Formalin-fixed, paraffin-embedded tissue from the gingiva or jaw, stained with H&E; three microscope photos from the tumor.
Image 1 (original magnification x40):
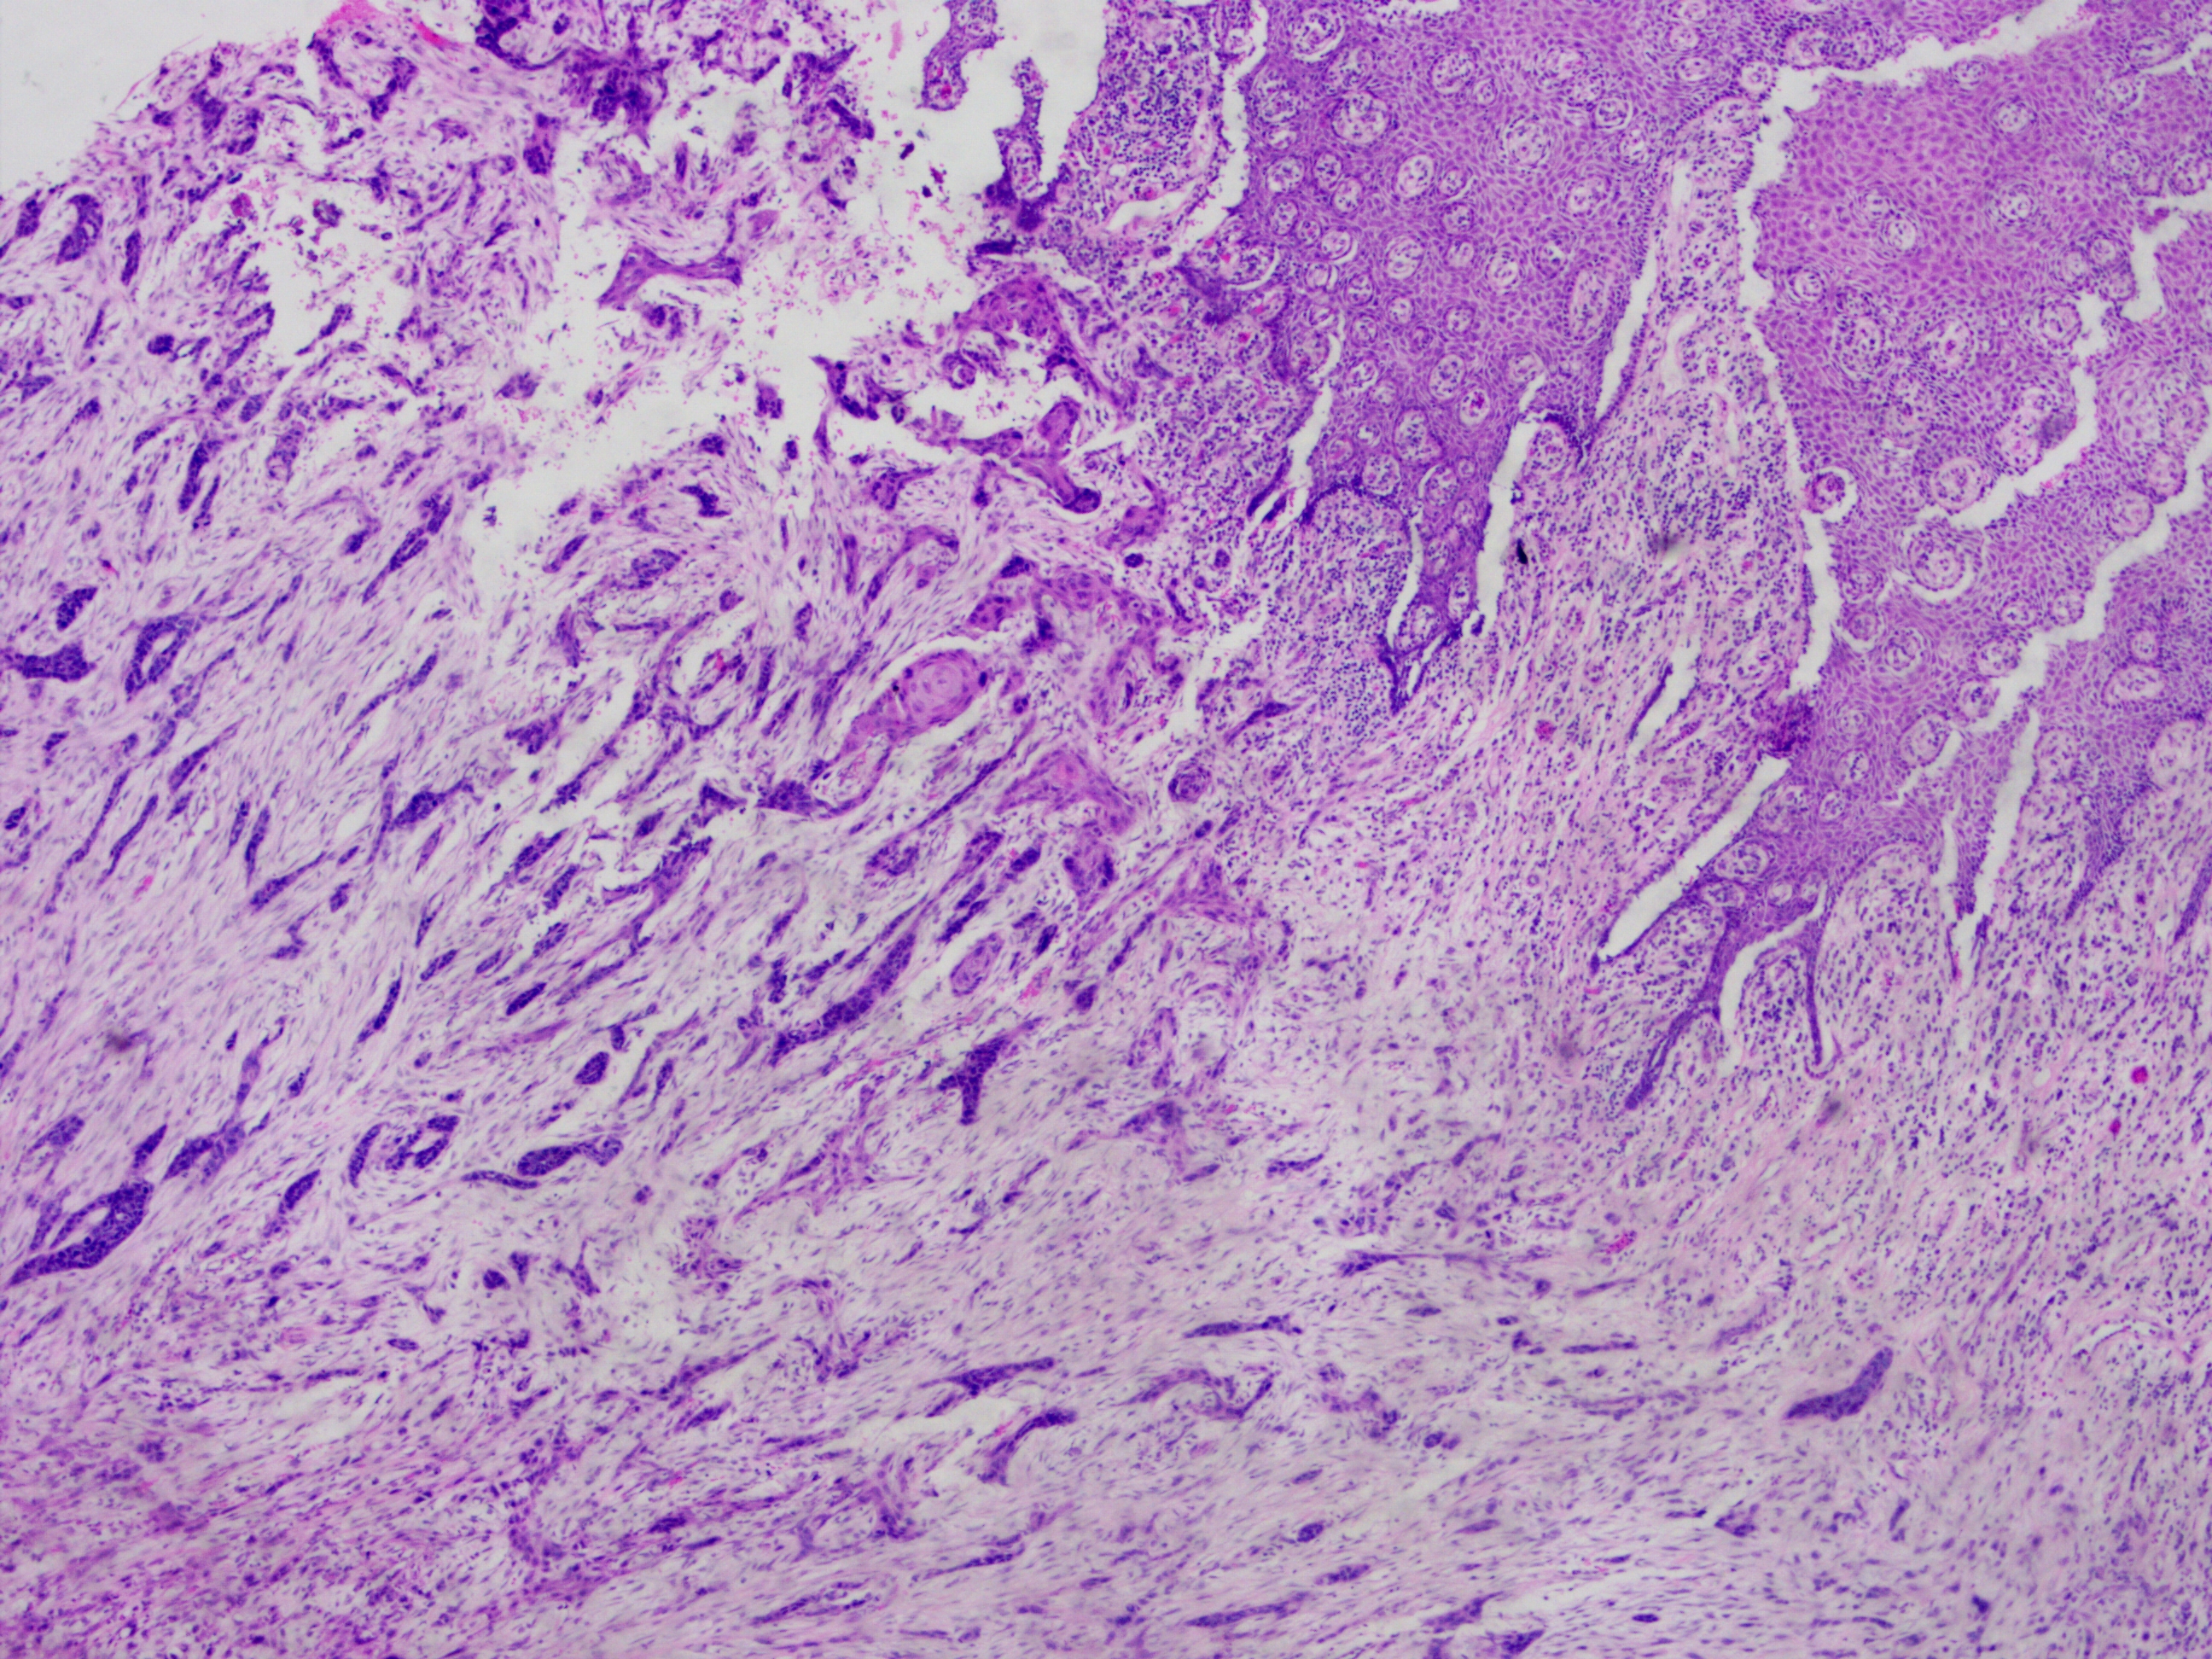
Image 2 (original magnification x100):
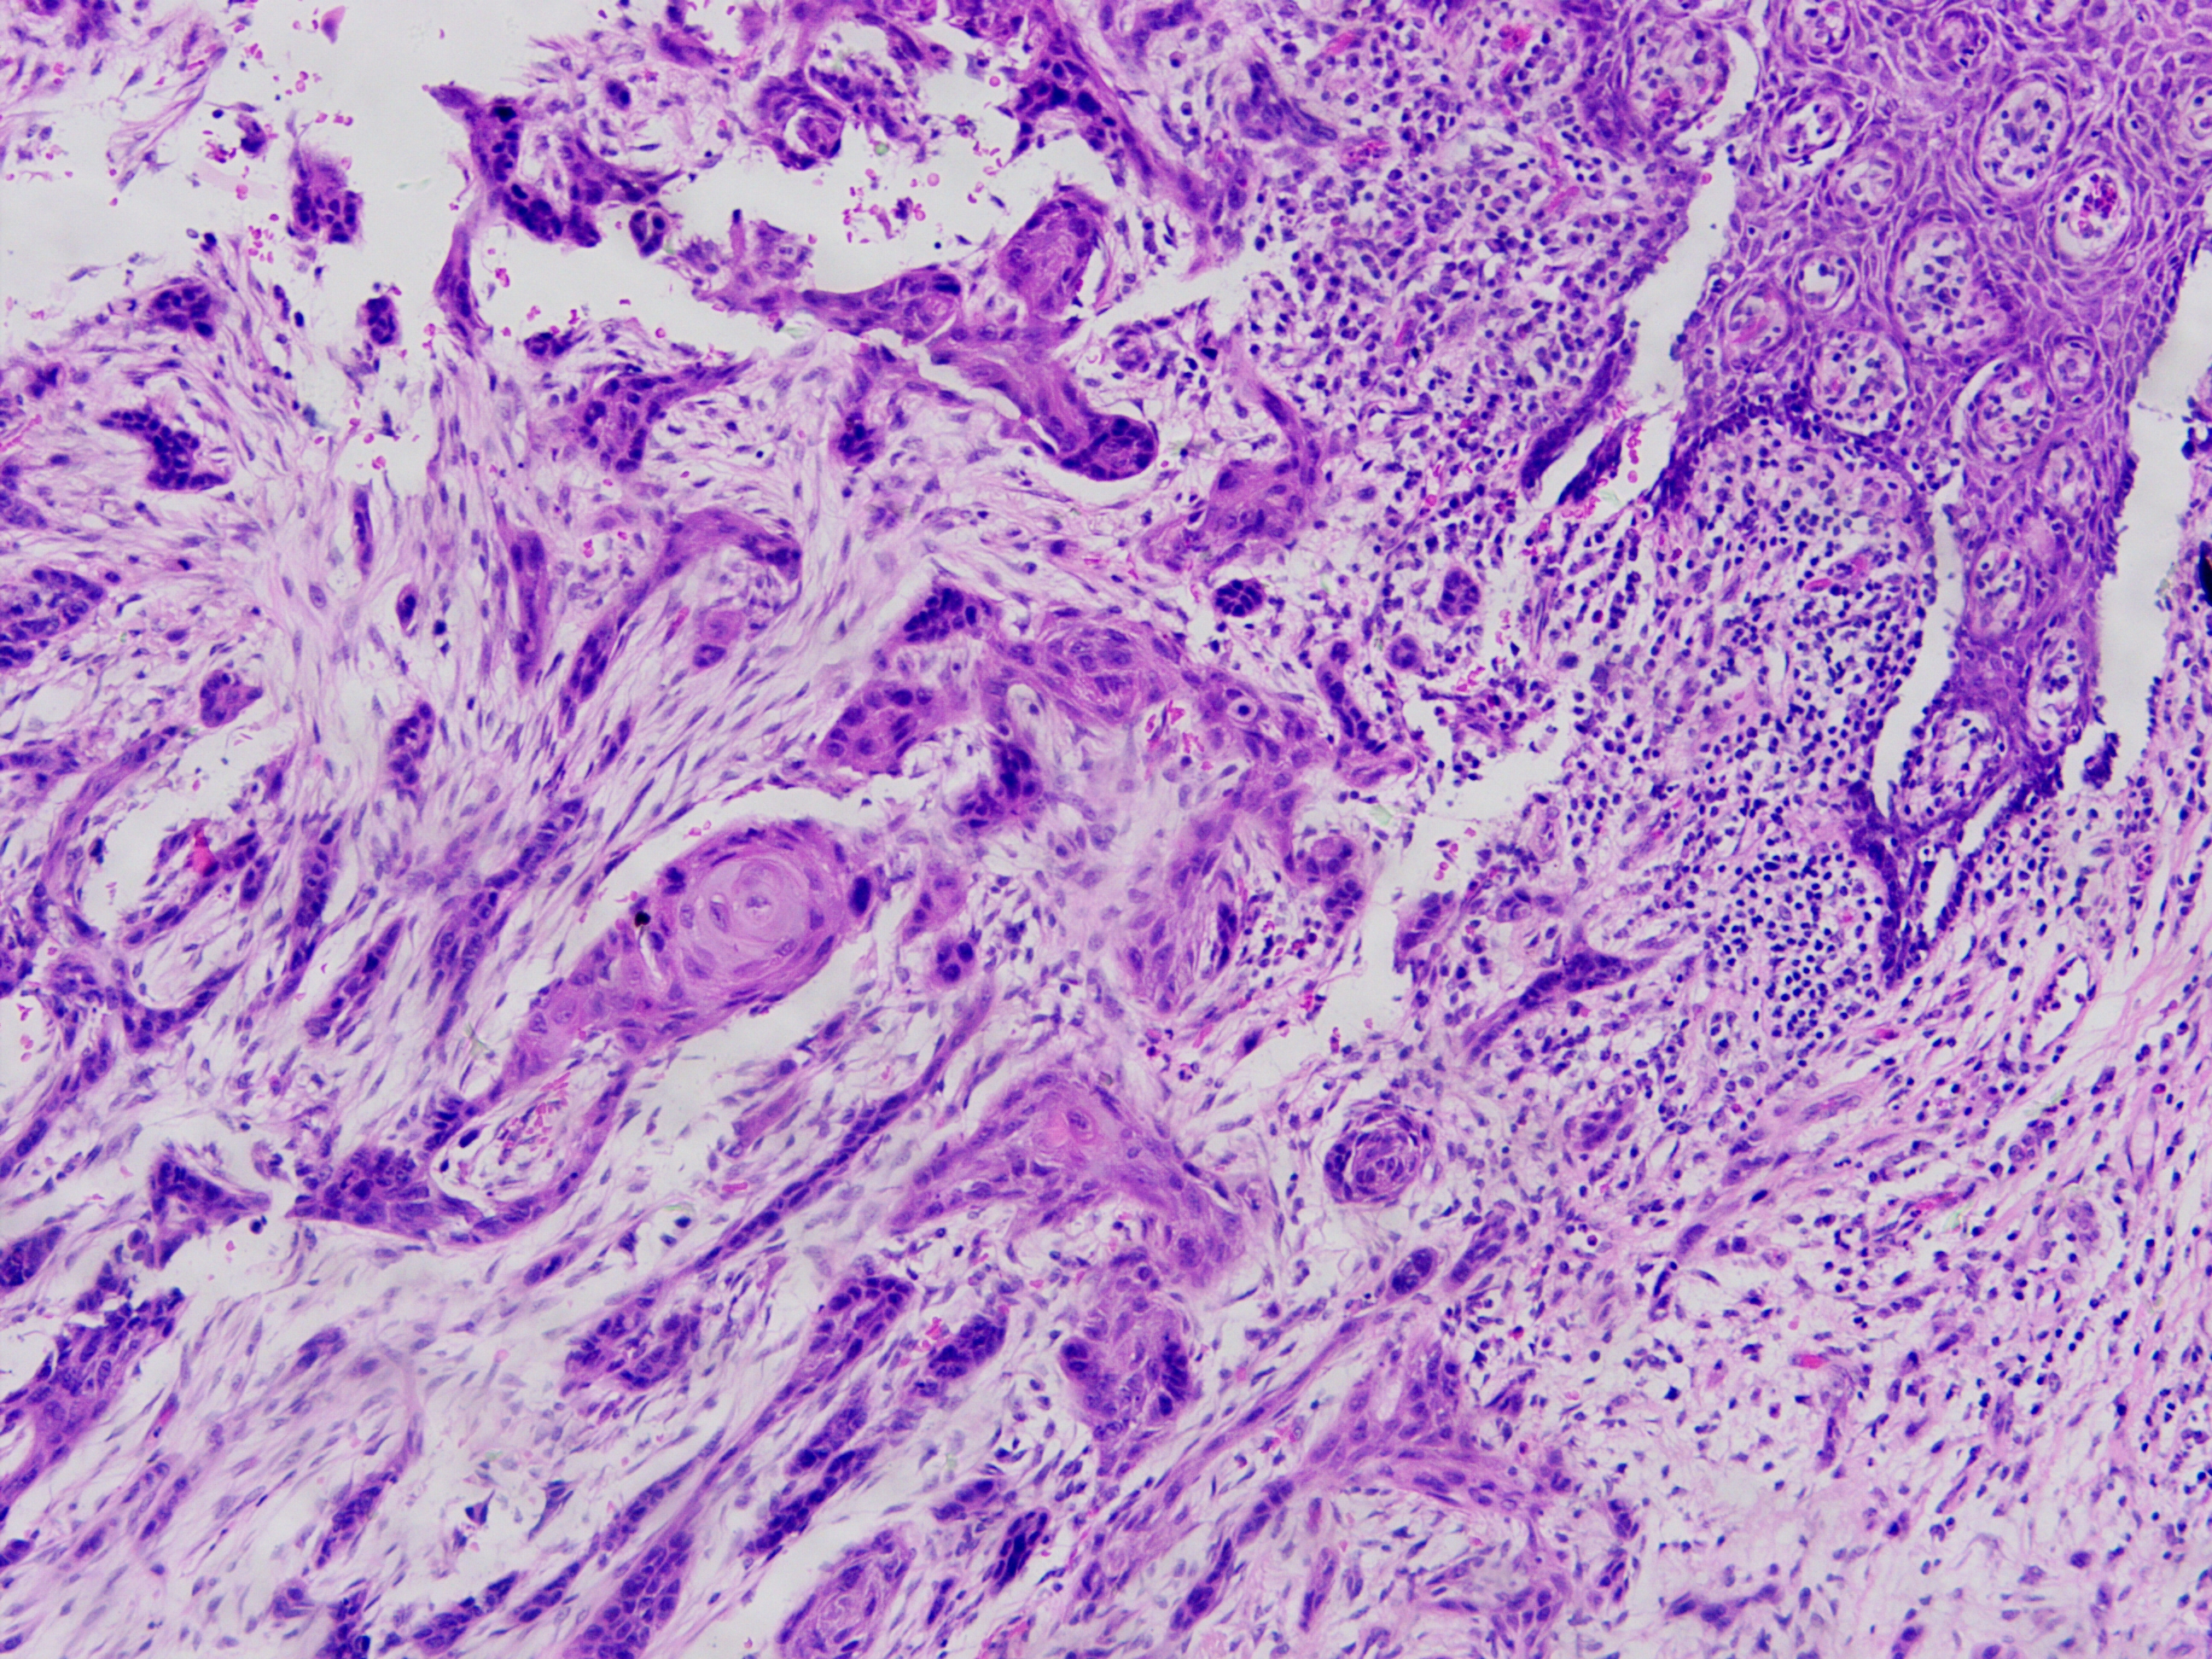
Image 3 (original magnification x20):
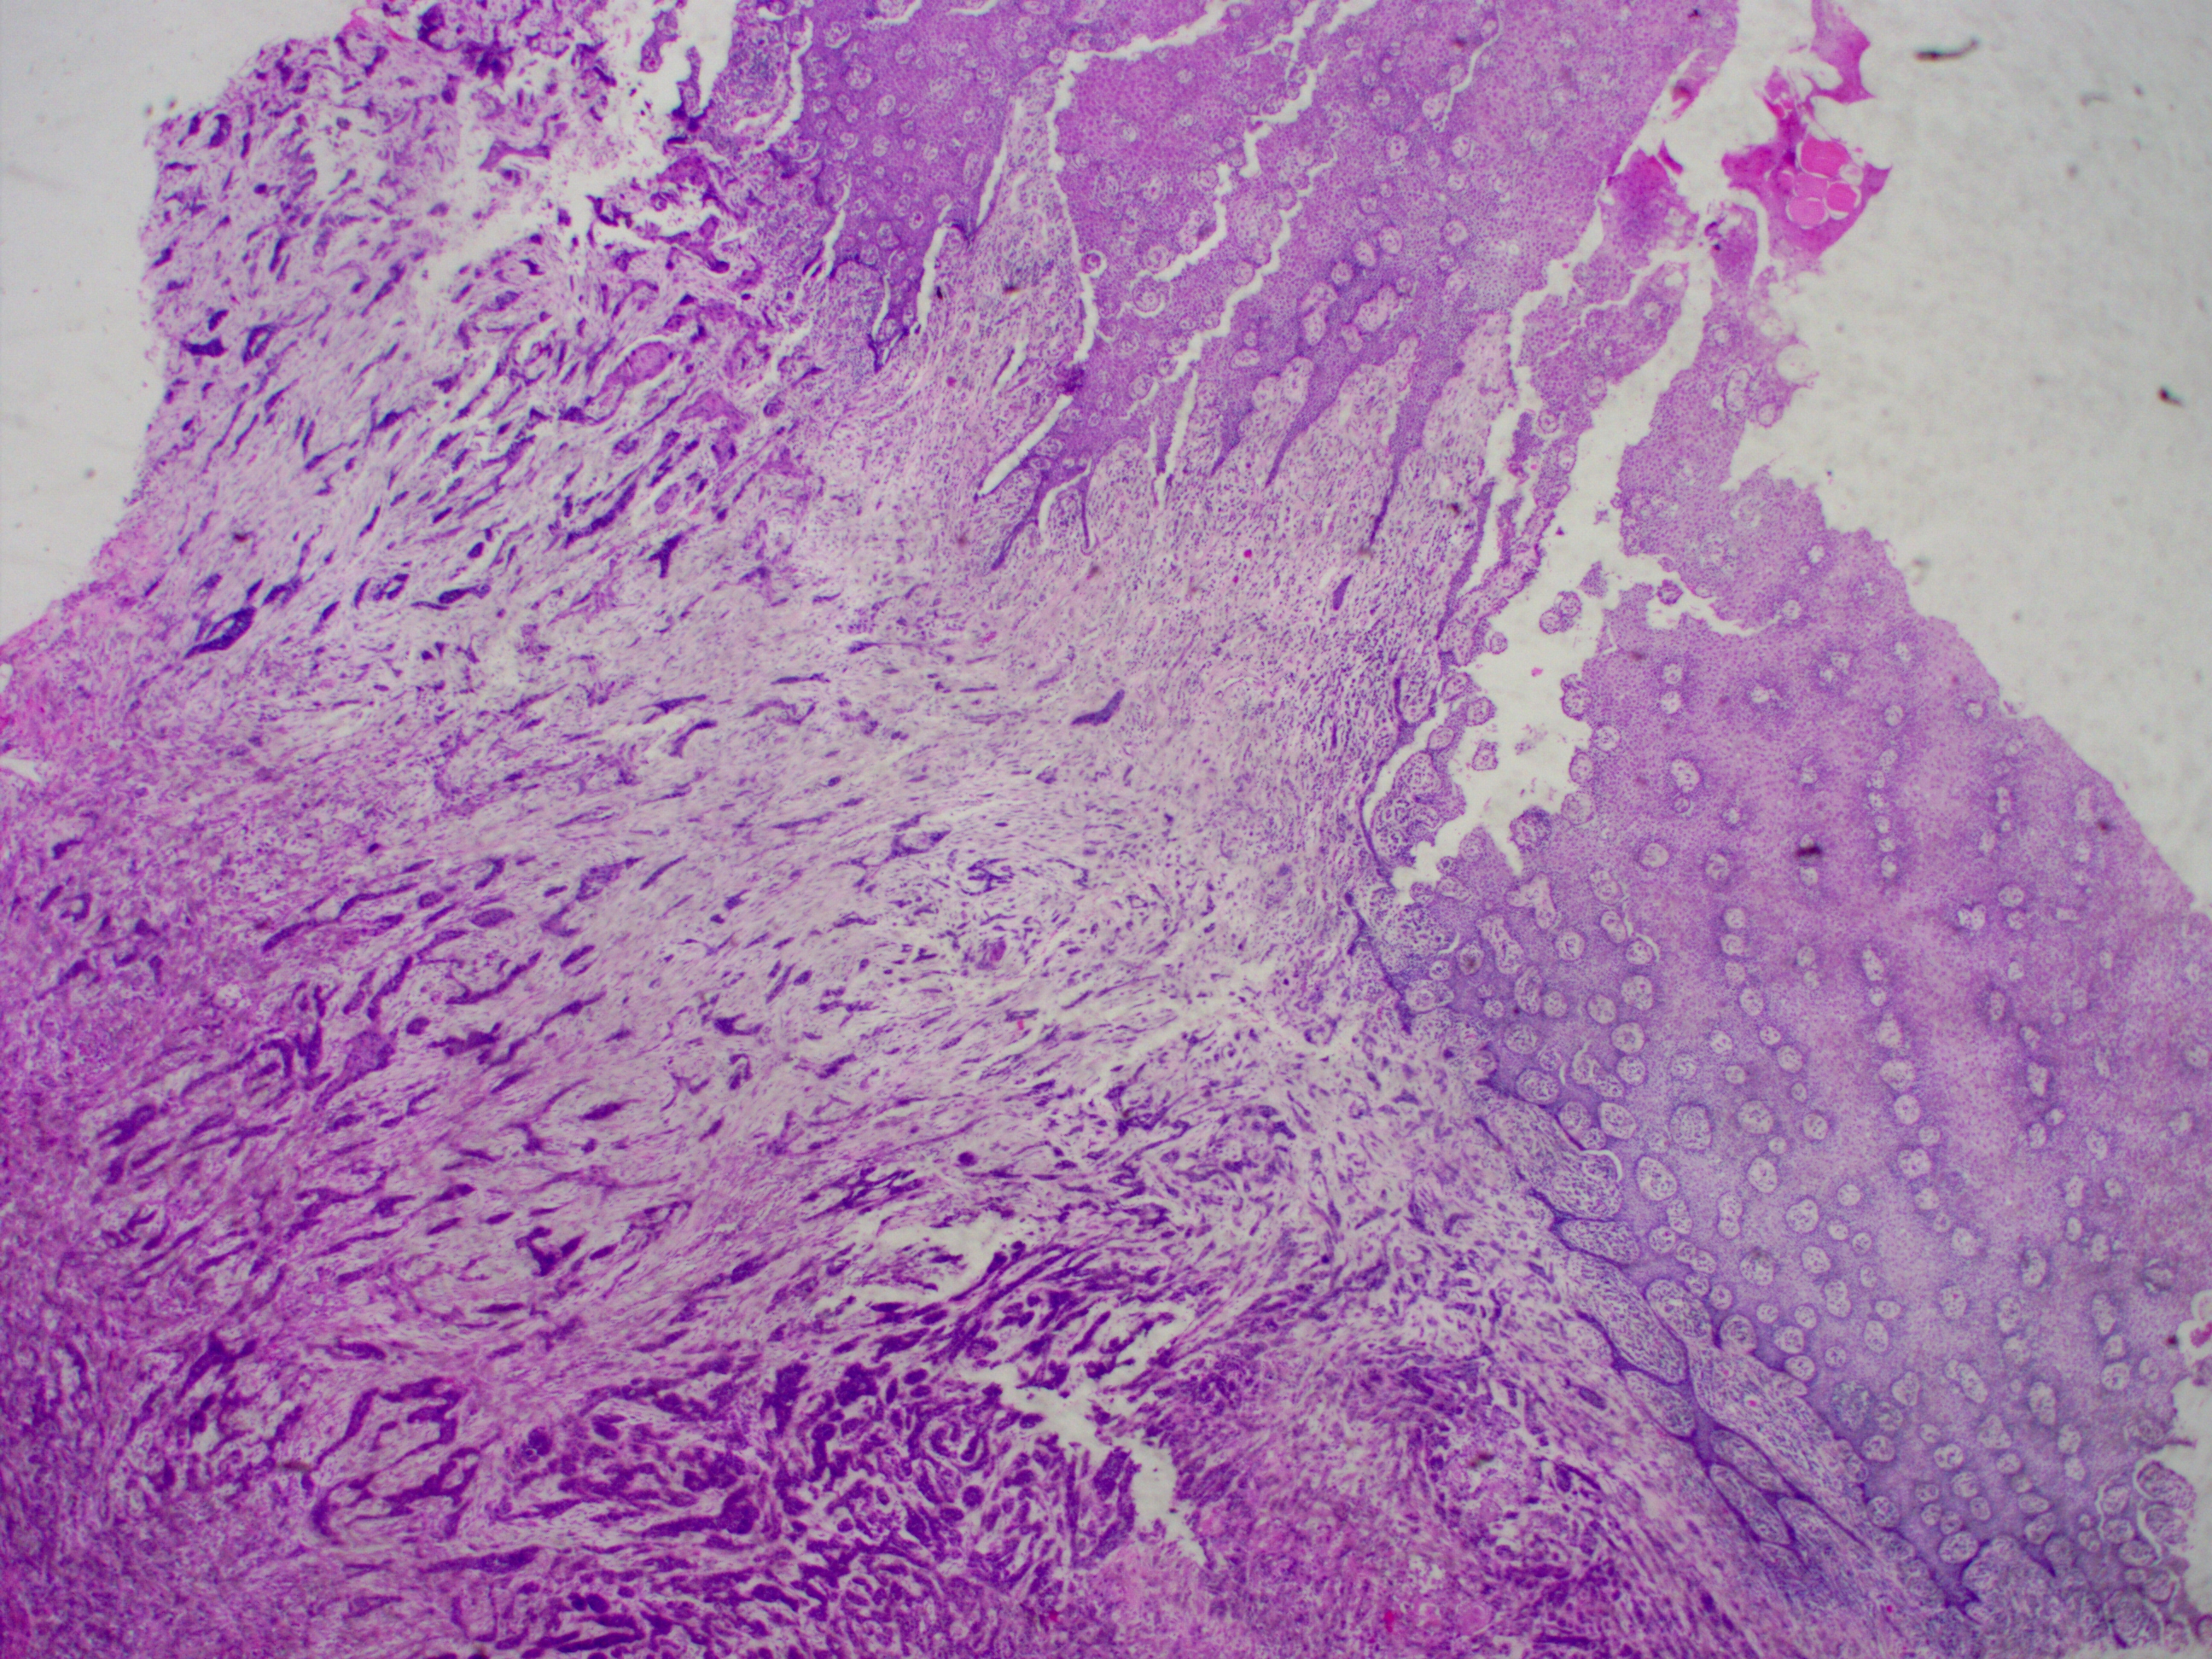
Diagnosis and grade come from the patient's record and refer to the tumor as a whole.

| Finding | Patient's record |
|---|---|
| Diagnosis | oral squamous cell carcinoma |
| Tumor differentiation | poorly differentiated |